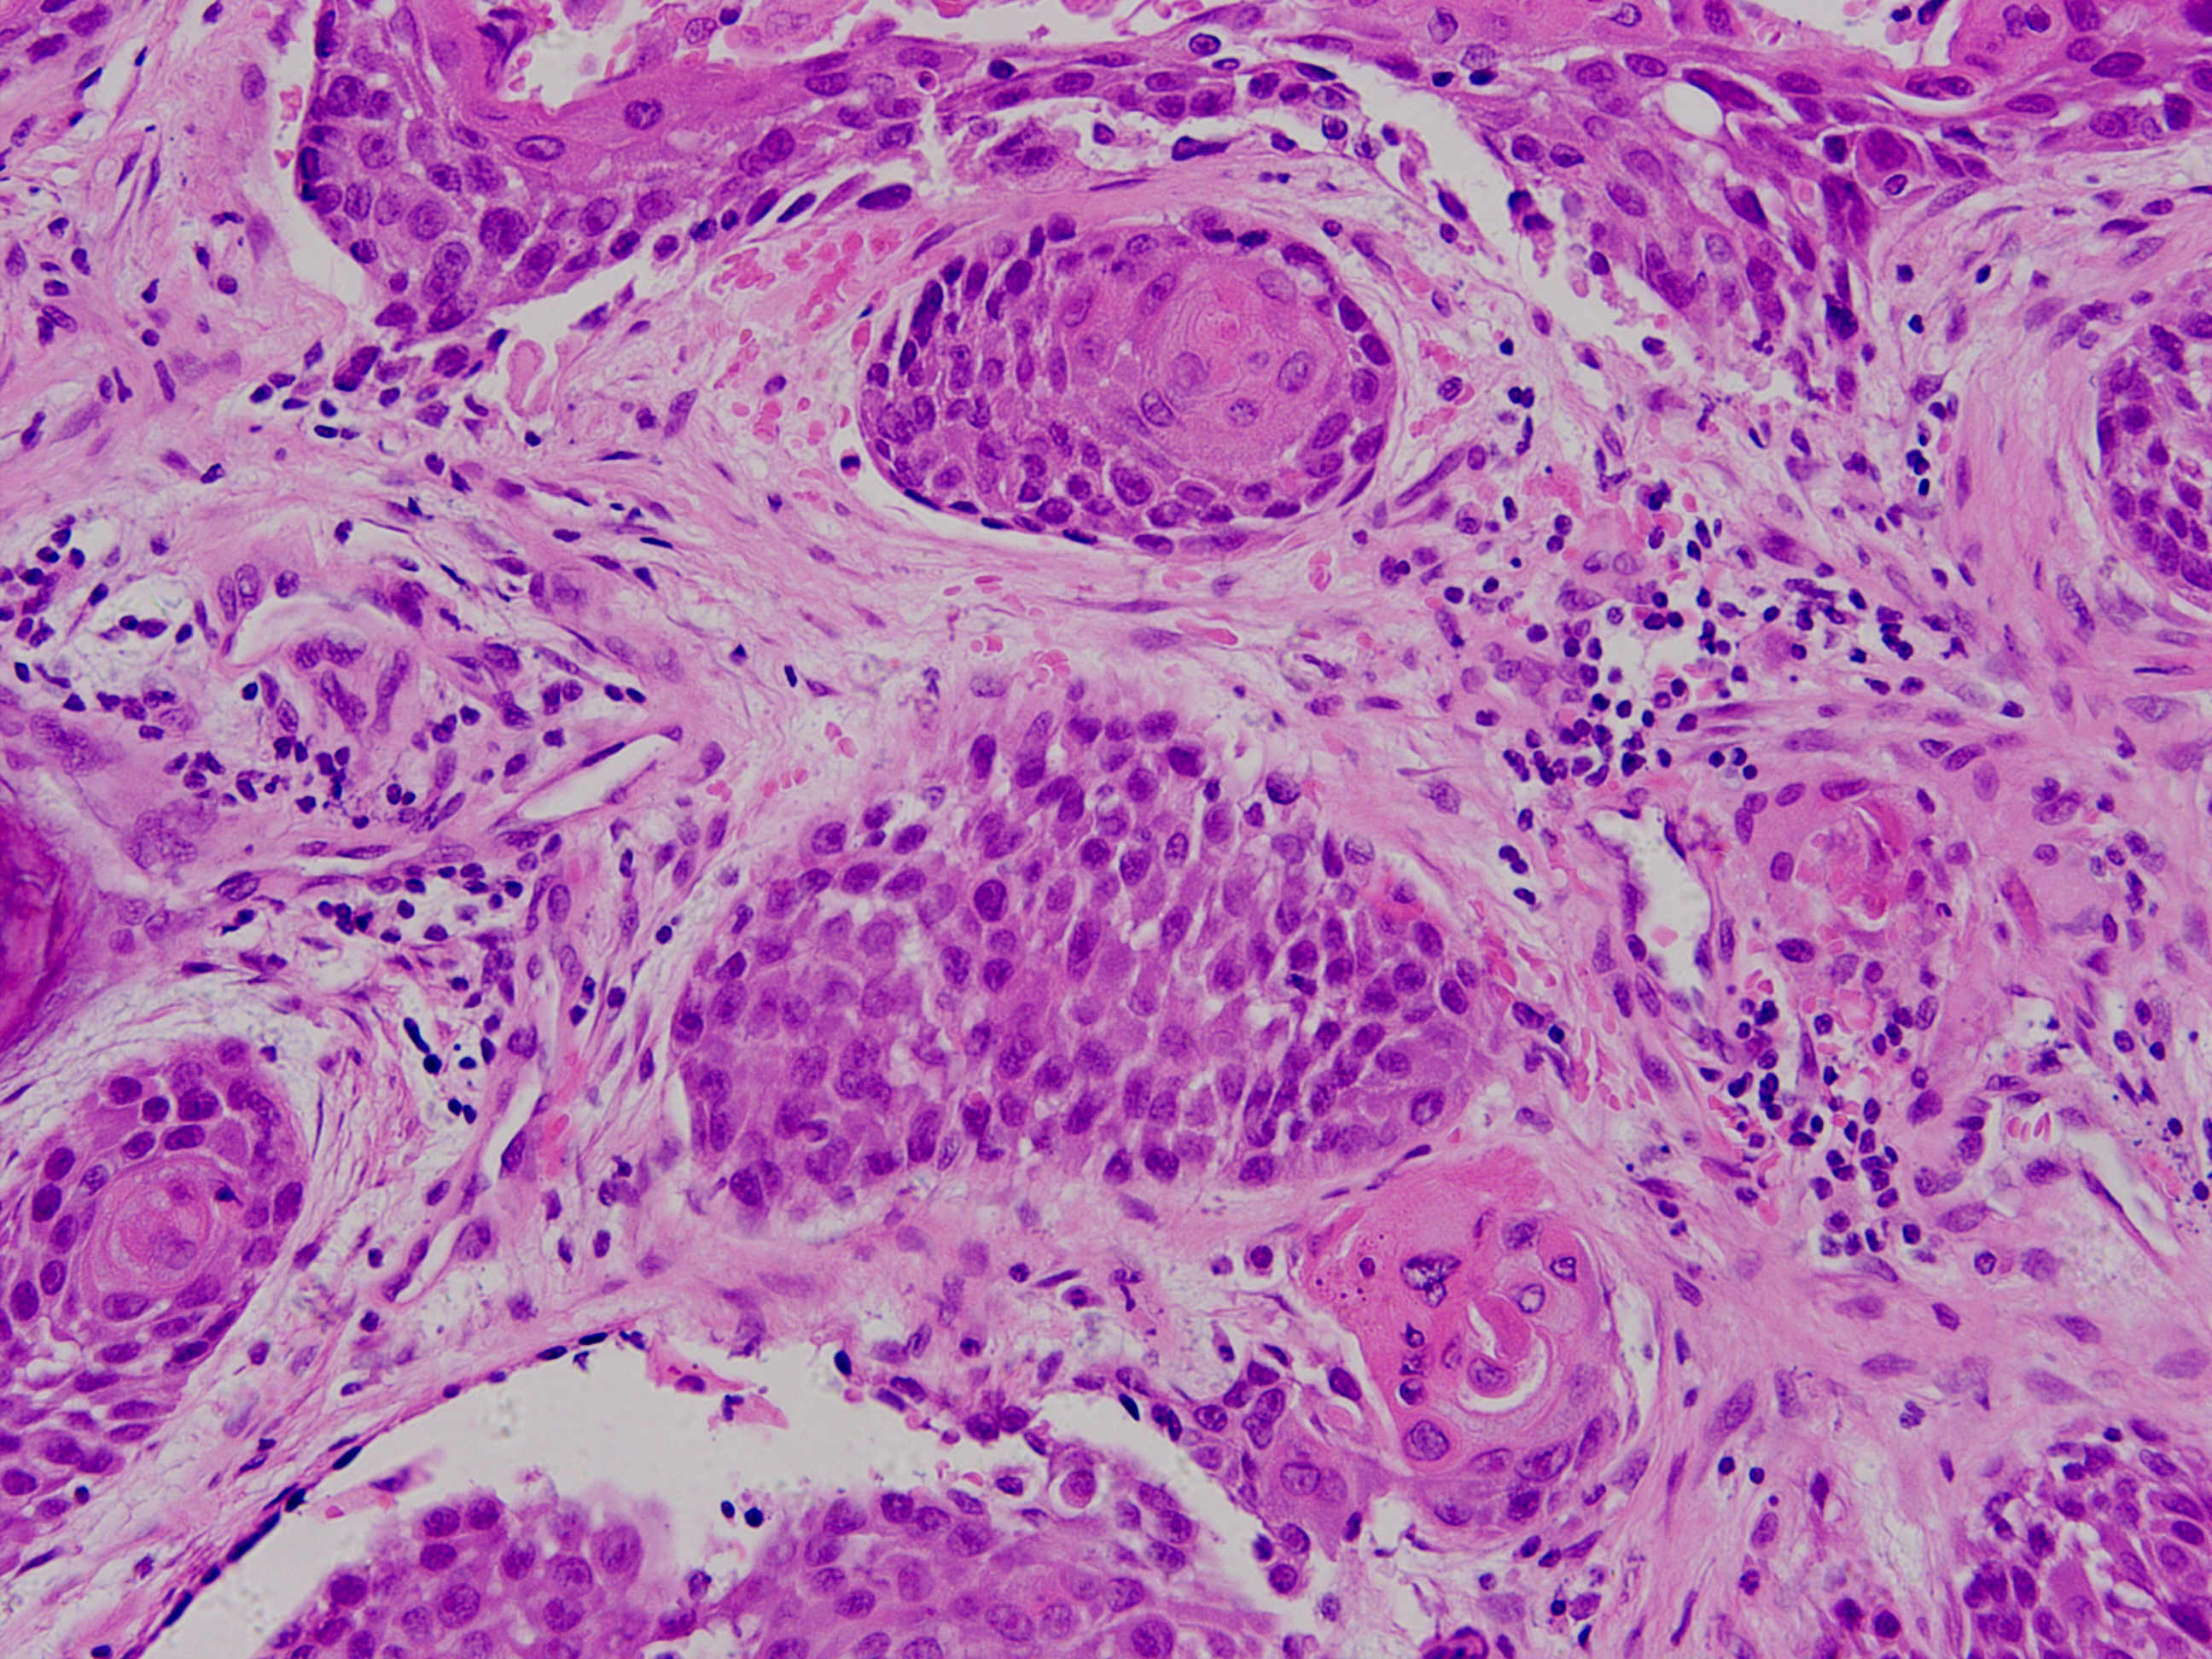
Image 1: H&E stain, original magnification x200.
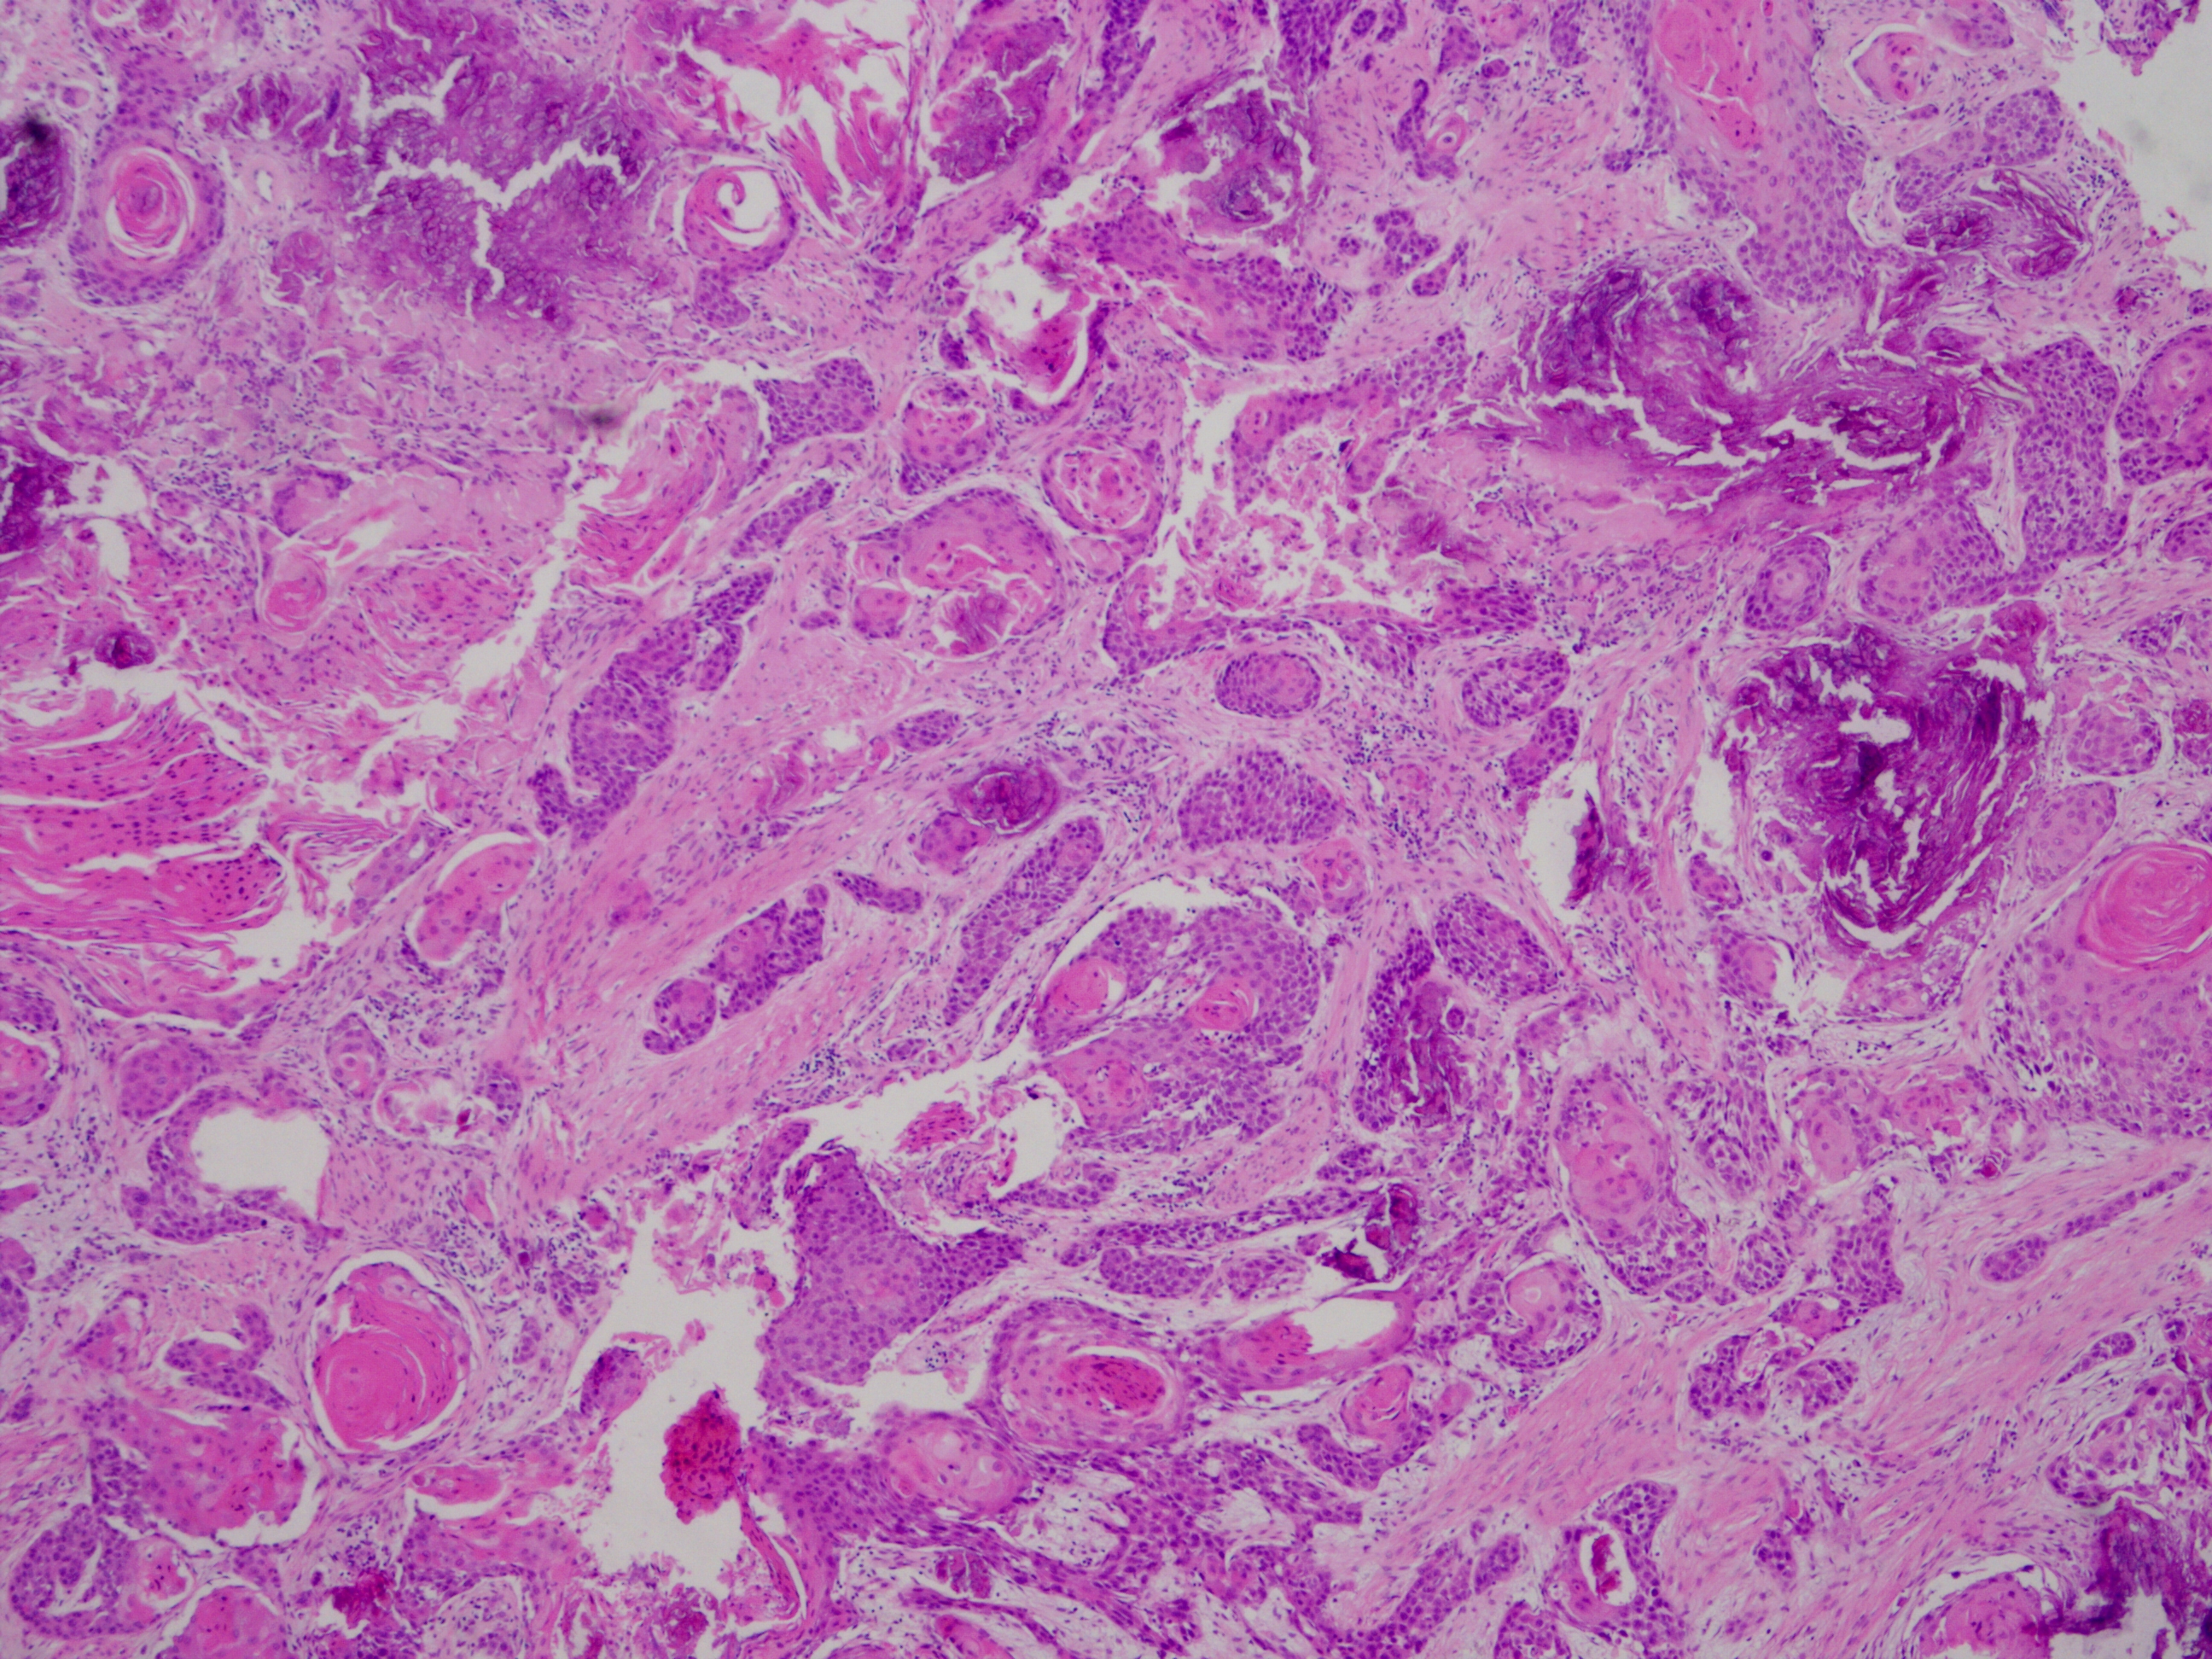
Image 2: H&E stain, original magnification x40.
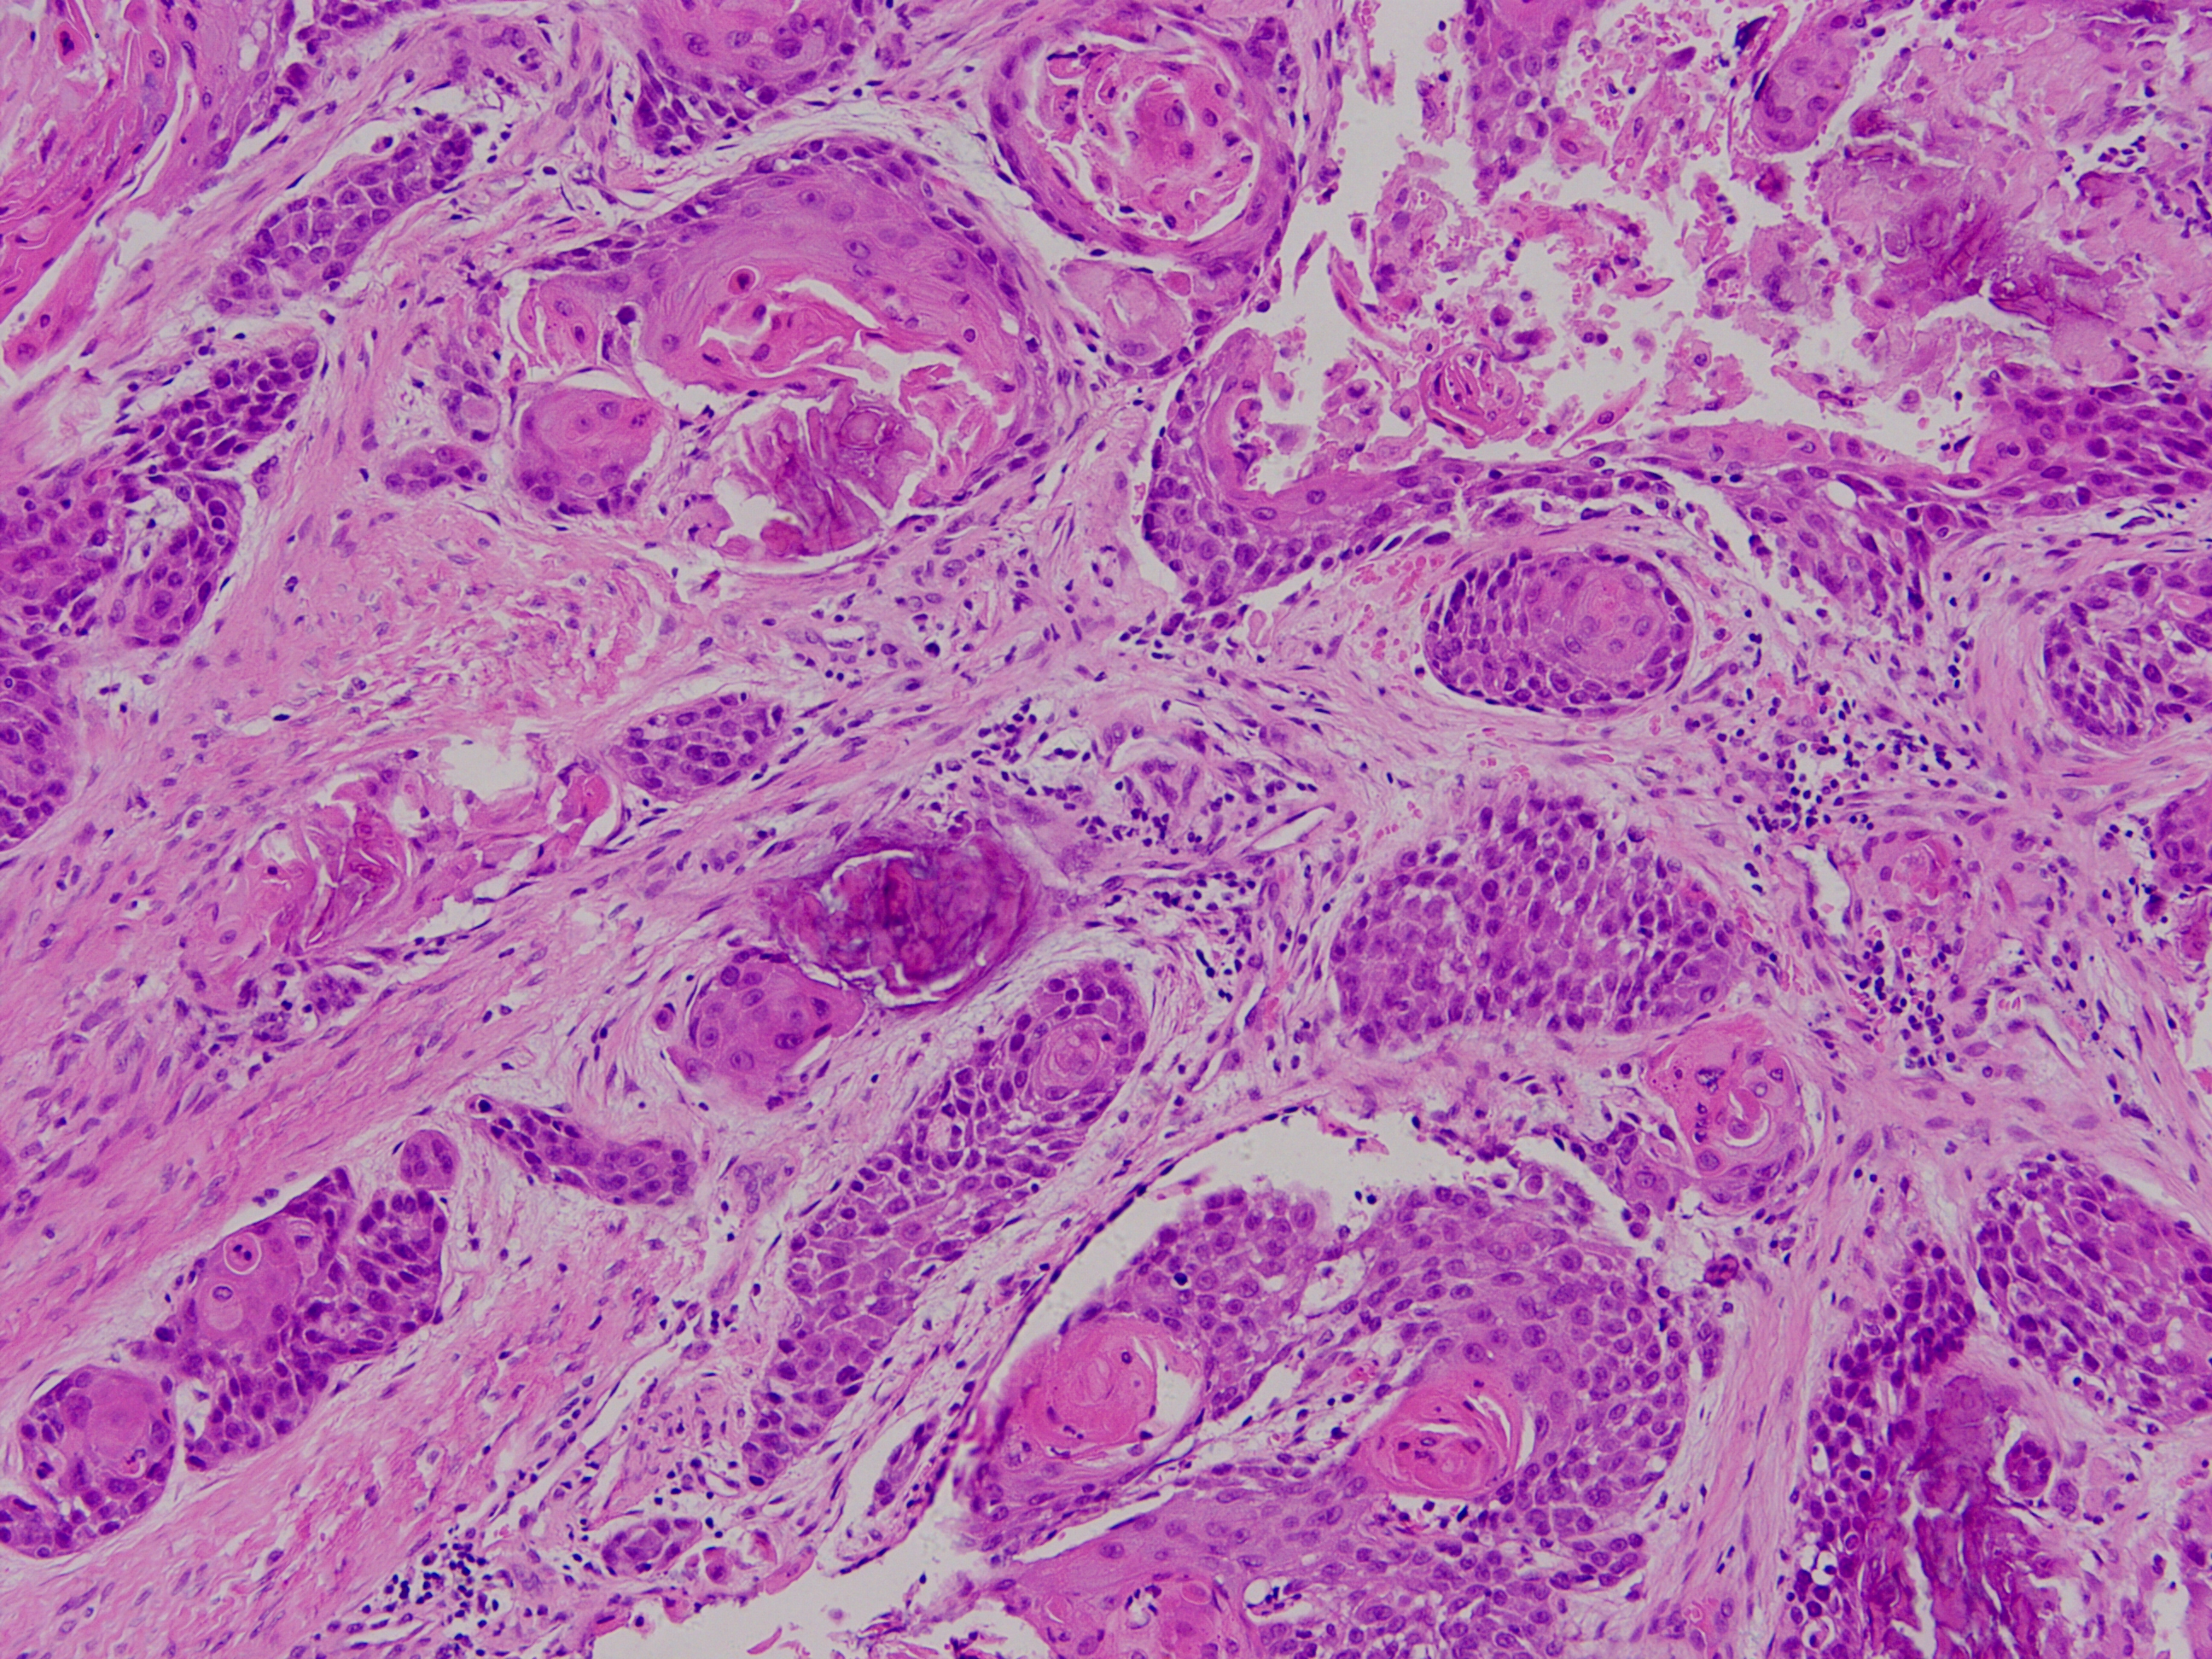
Image 3: H&E stain, original magnification x100.
H&E section from the gingiva or jaw showing the lesion.
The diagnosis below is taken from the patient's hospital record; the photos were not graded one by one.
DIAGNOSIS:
Squamous cell carcinoma, moderately differentiated.